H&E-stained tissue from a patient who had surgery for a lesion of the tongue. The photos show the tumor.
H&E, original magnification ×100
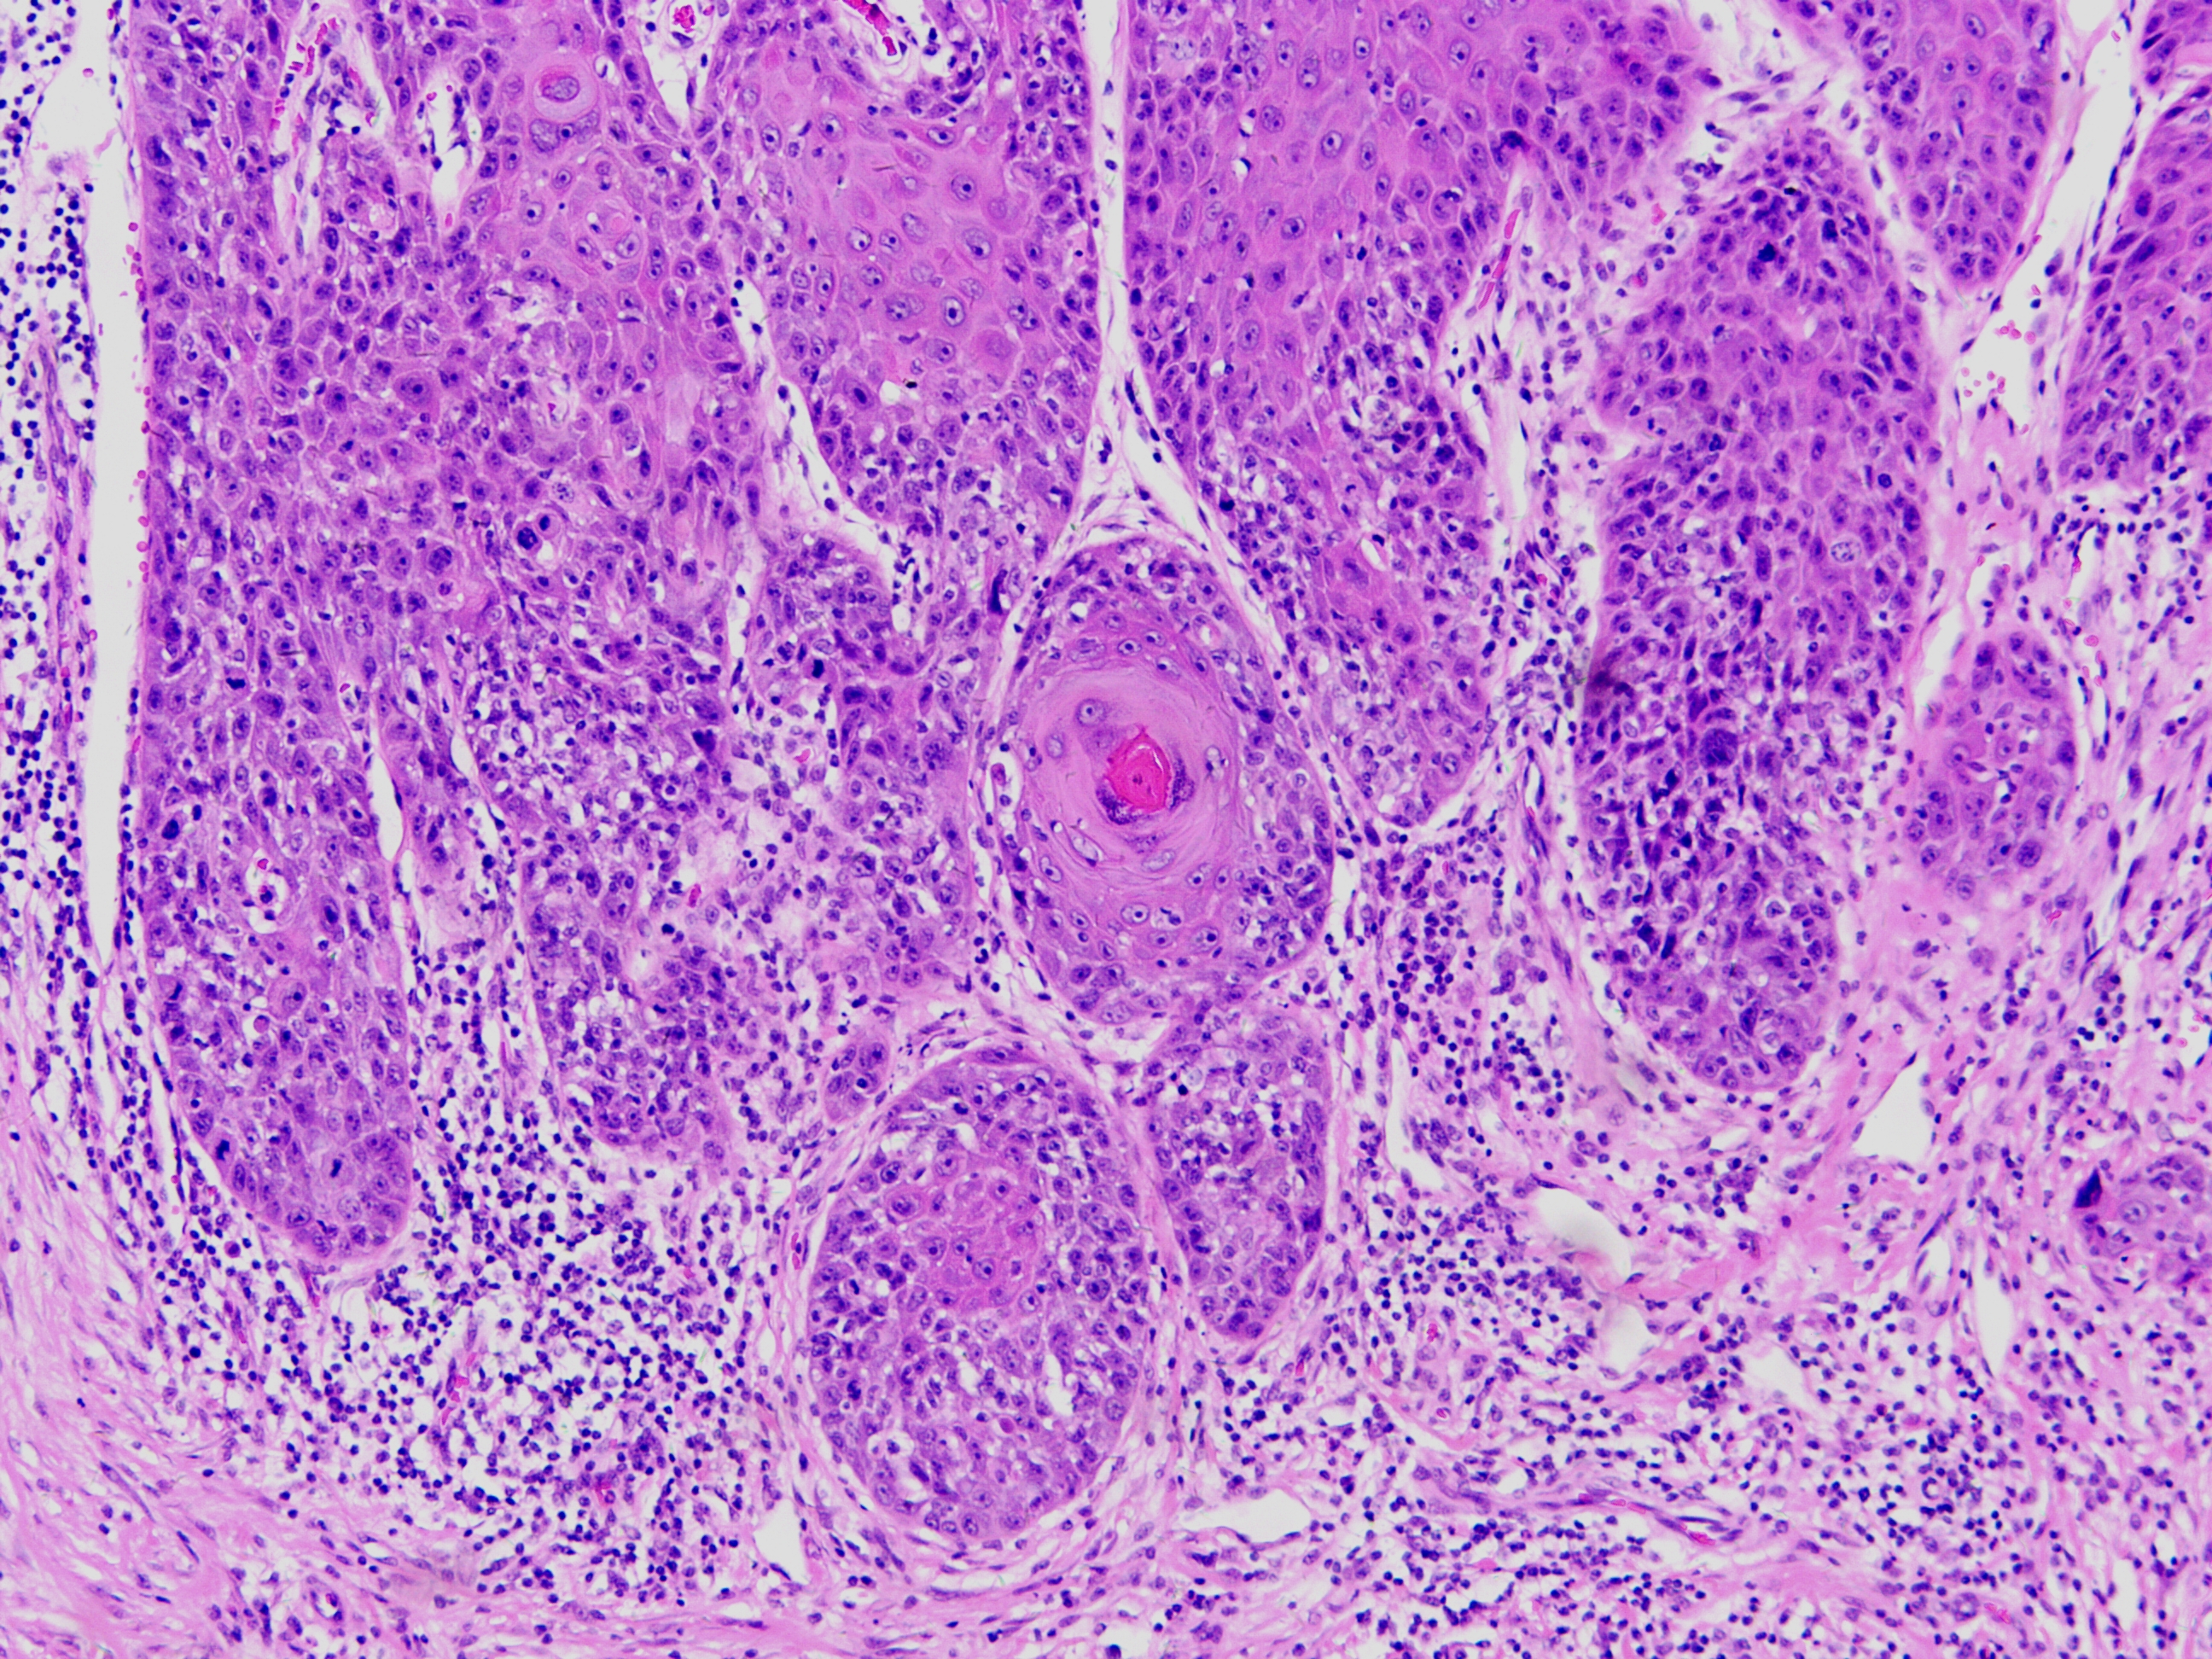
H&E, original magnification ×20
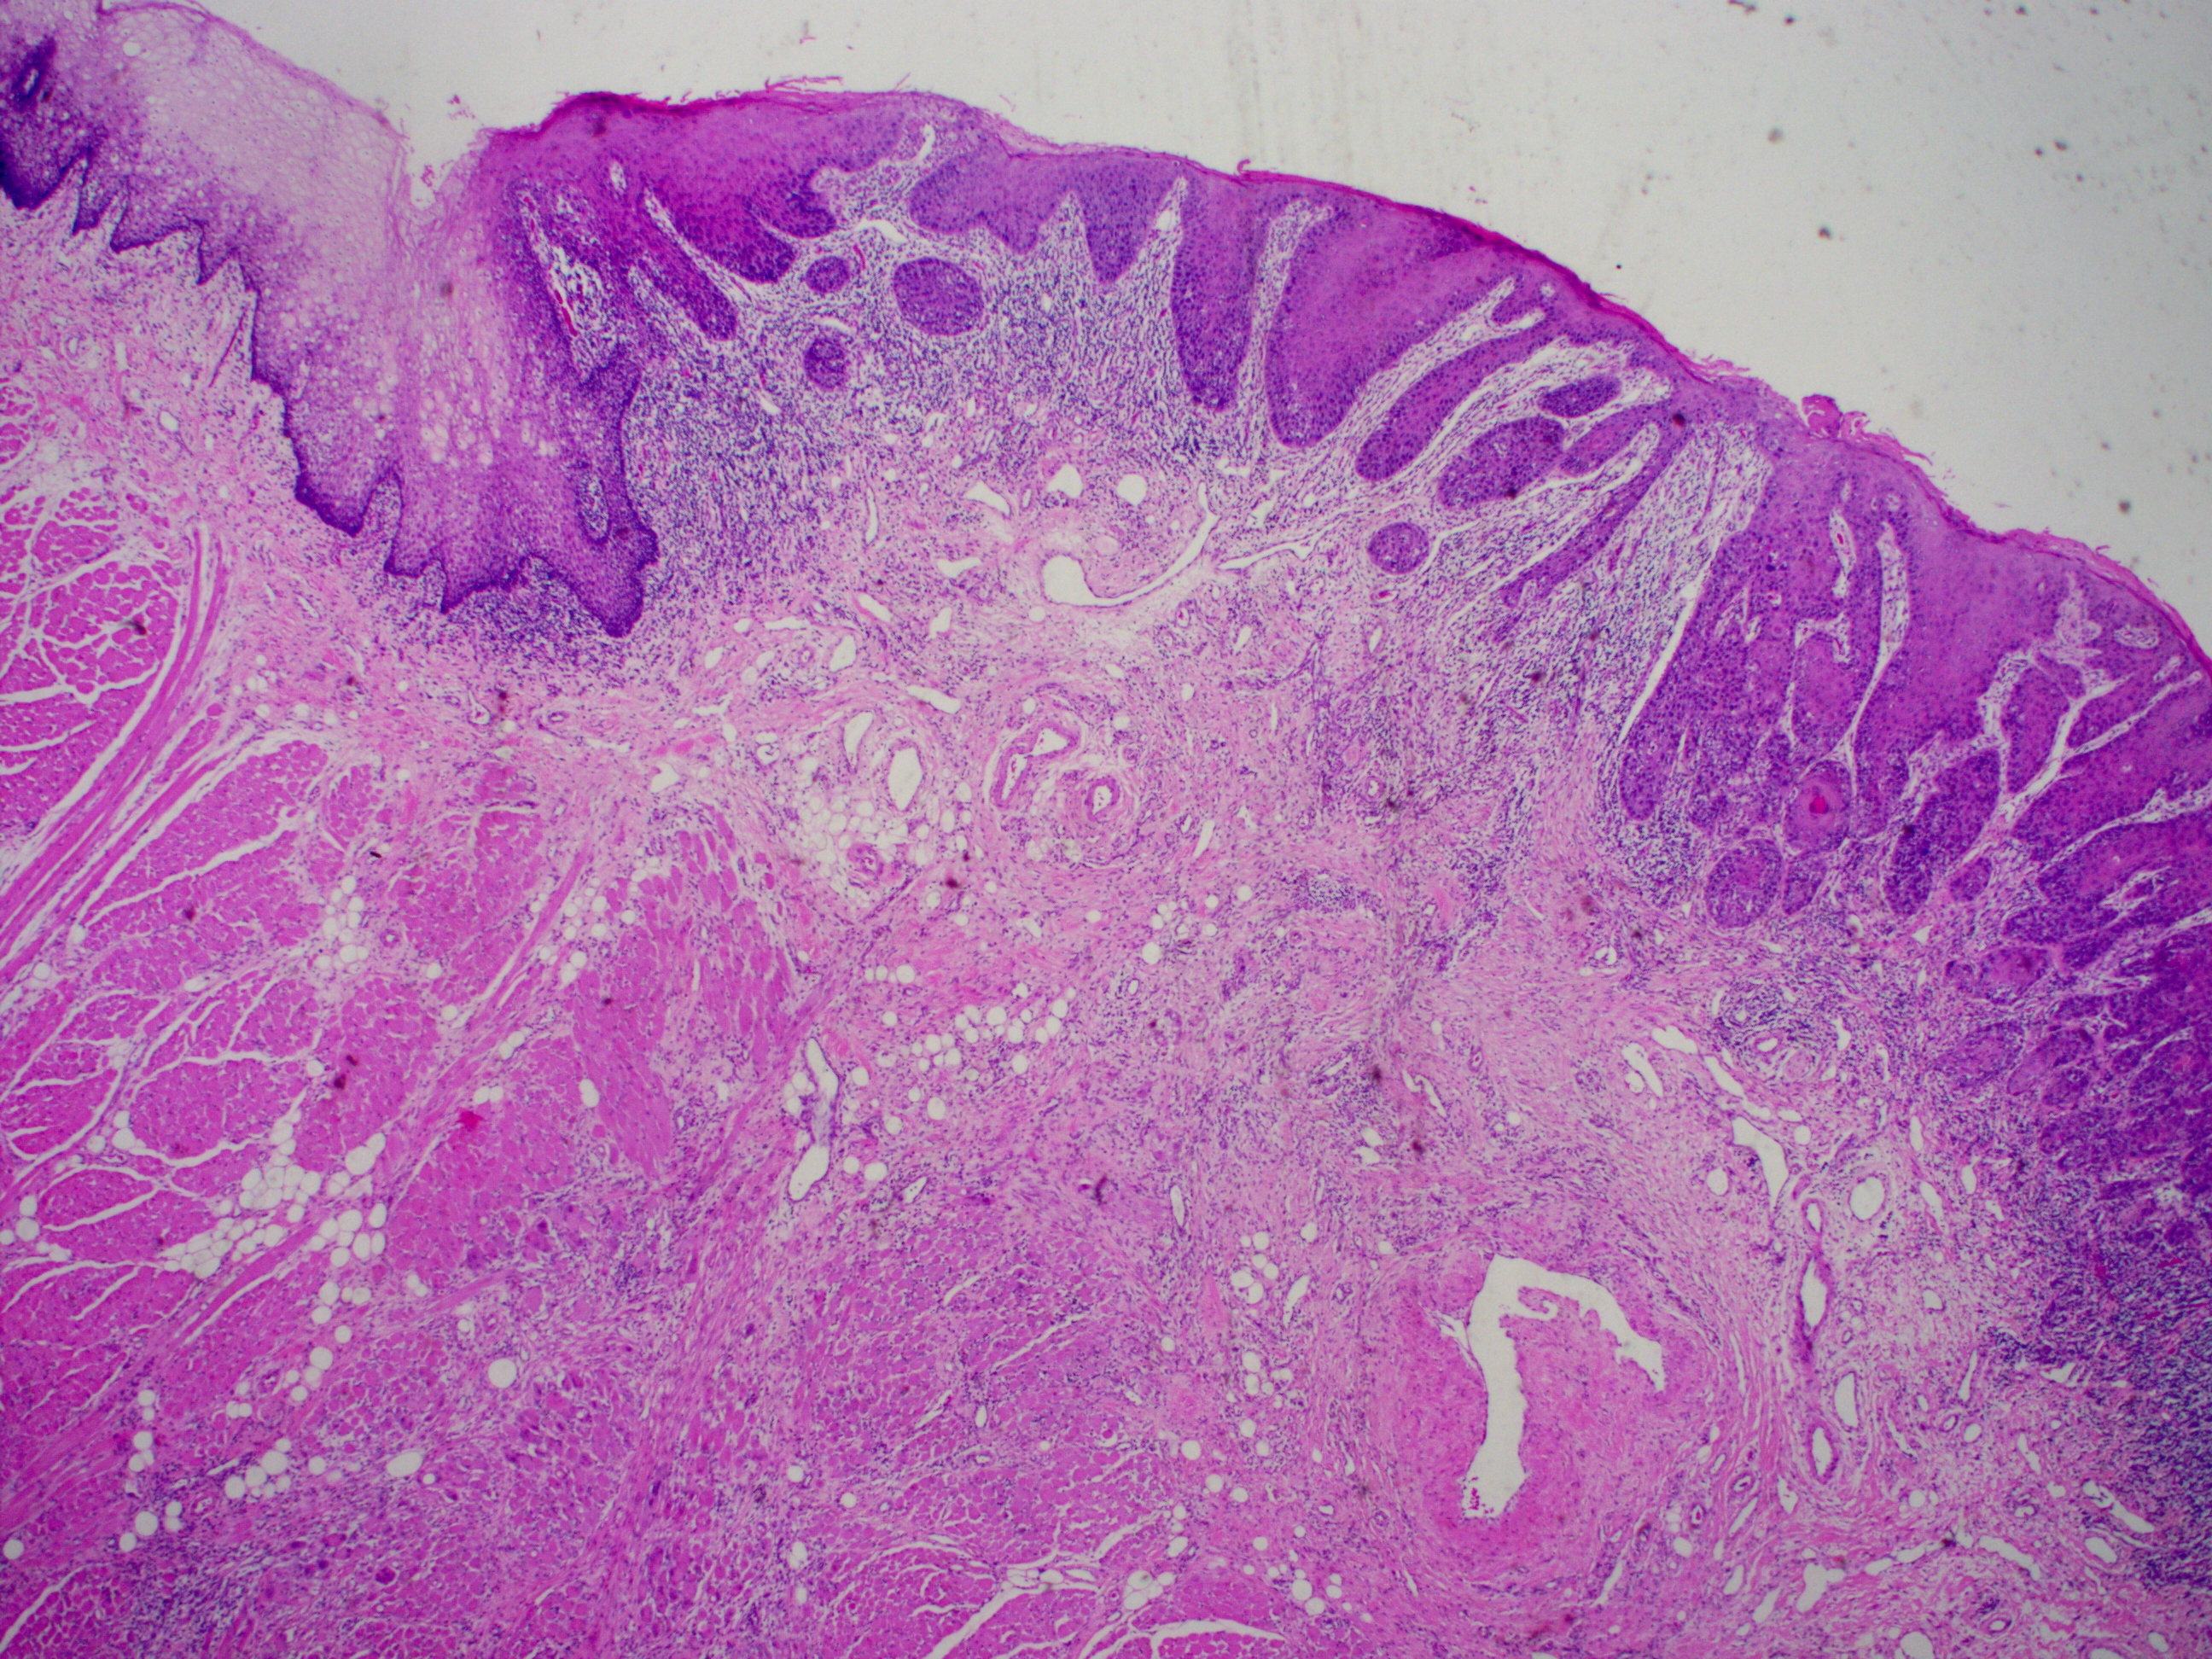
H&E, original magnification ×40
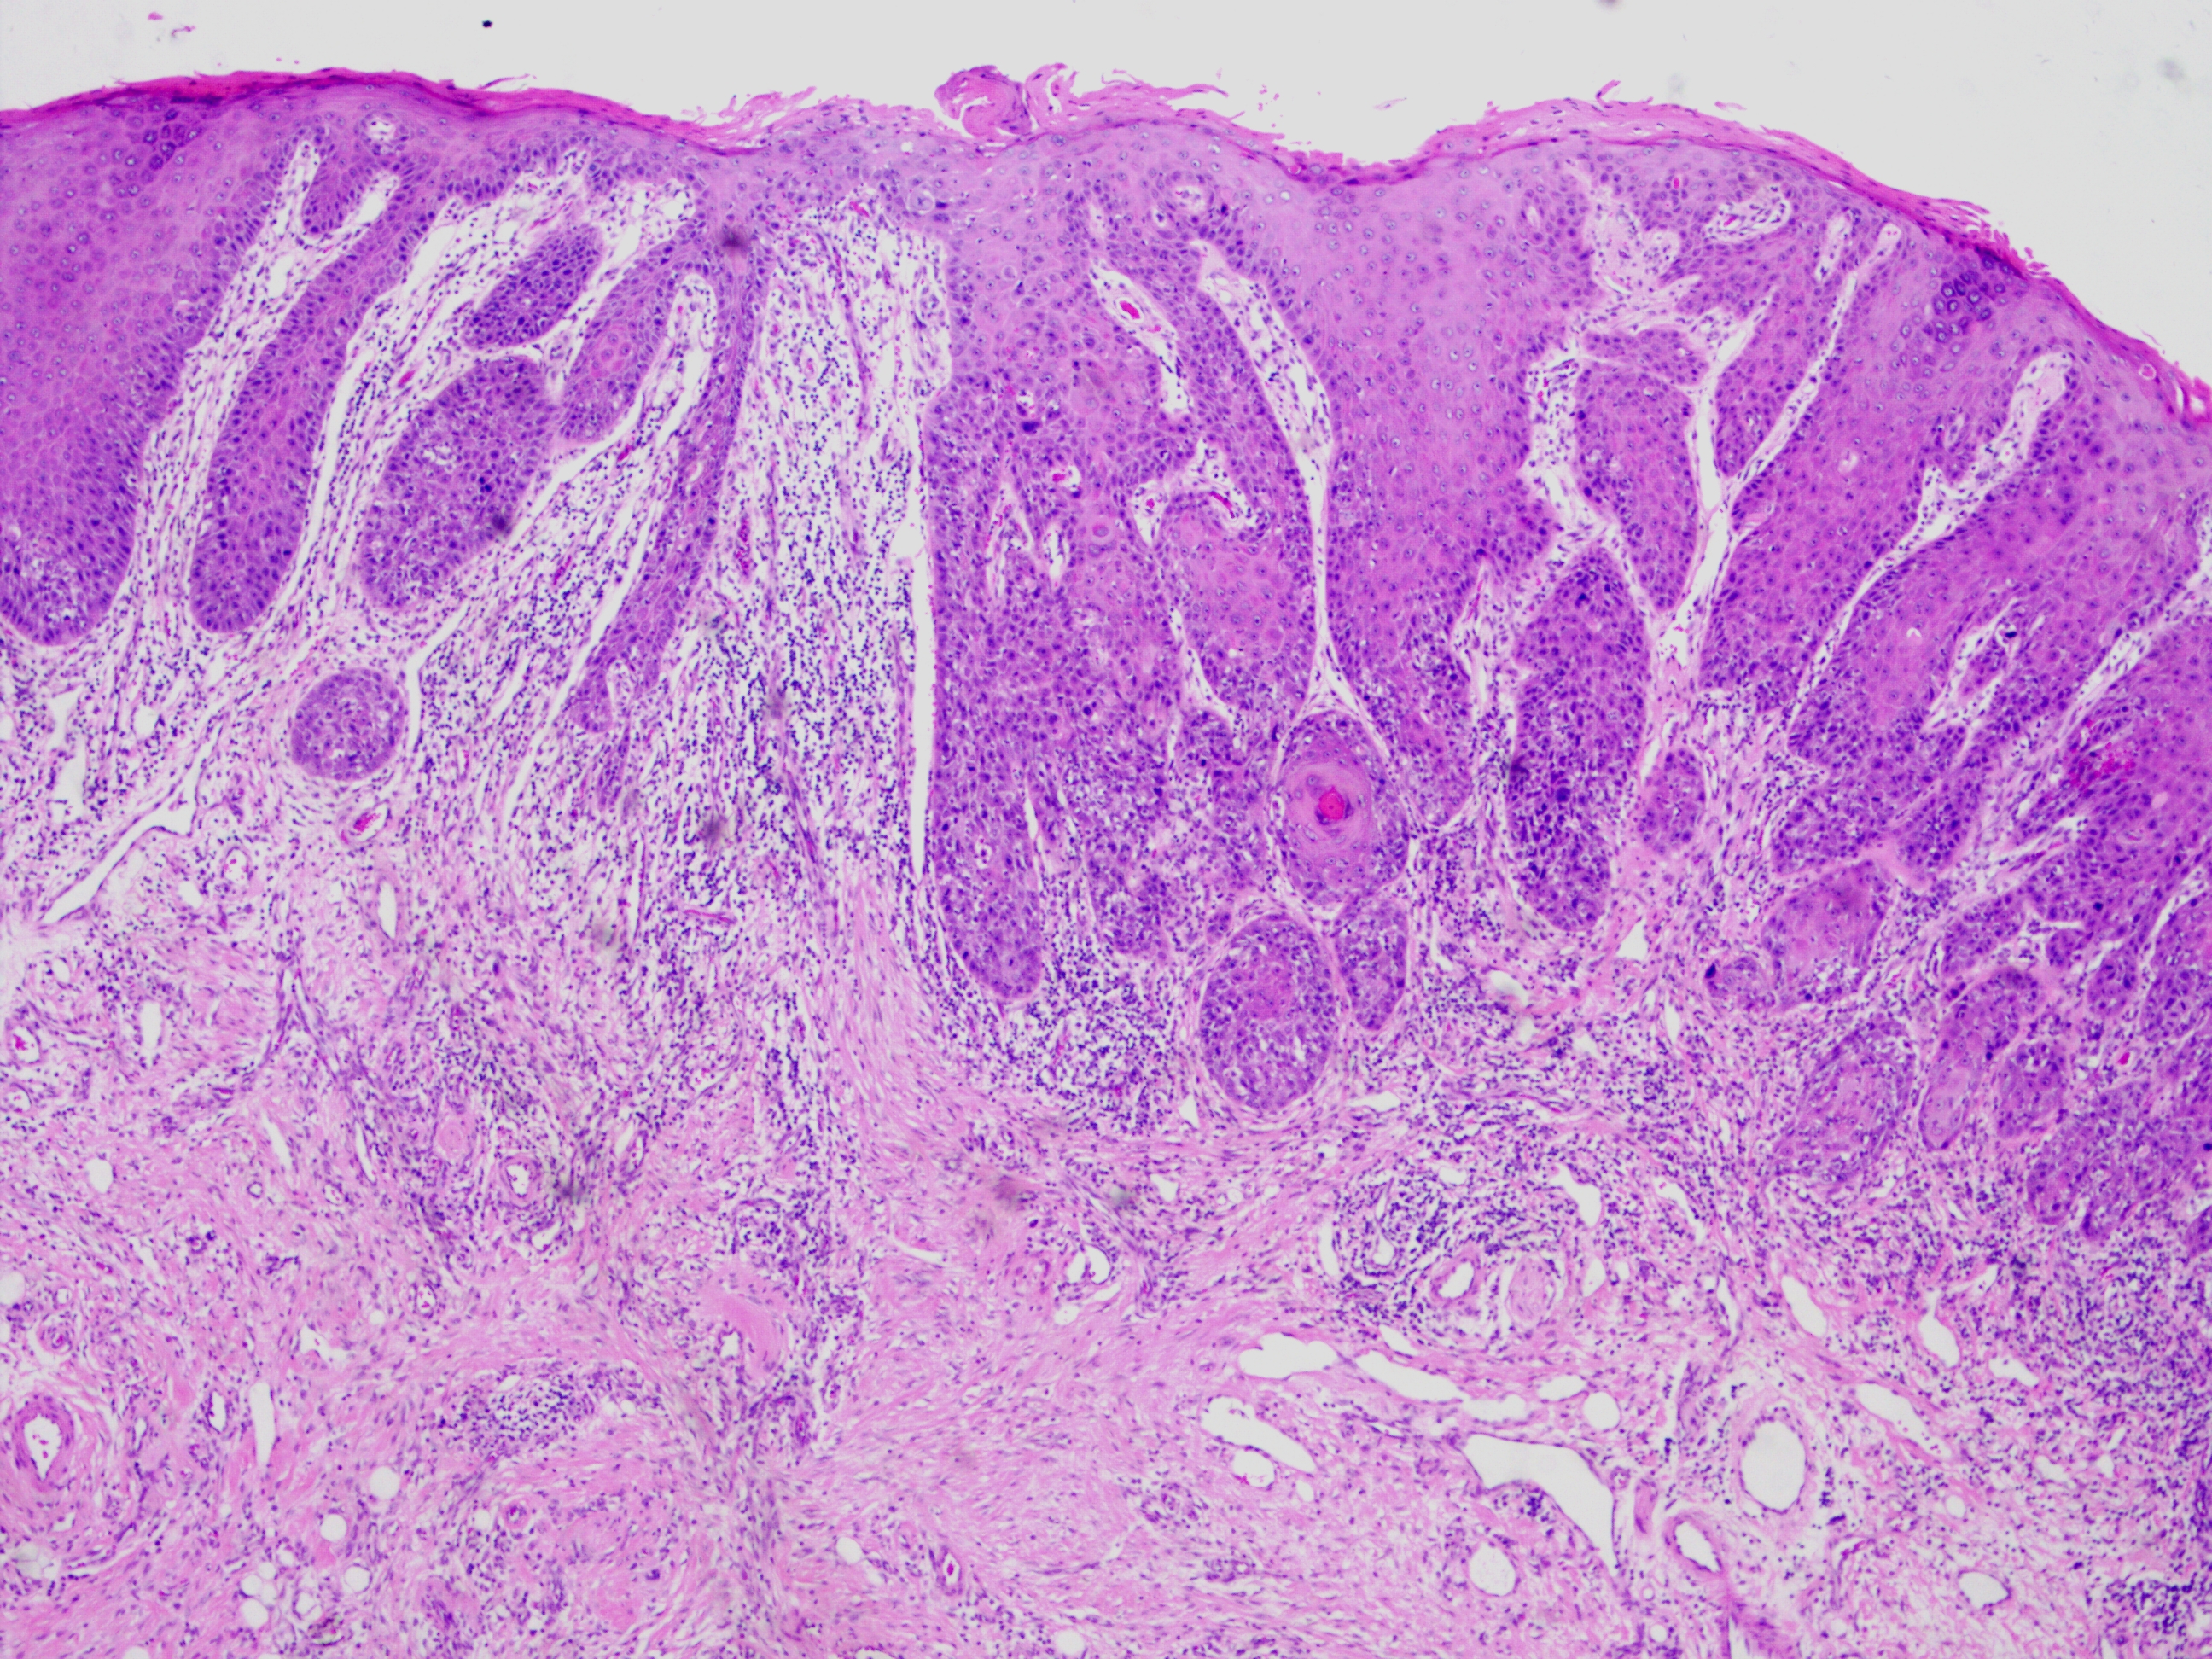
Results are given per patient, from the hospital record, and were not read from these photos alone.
{"diagnosis": "oral squamous cell carcinoma", "differentiation": "well differentiated", "recorded_in_chart": {"perineural_invasion": false, "vascular_invasion": false, "lymph_node_metastasis": false, "resection_margin": "negative"}}